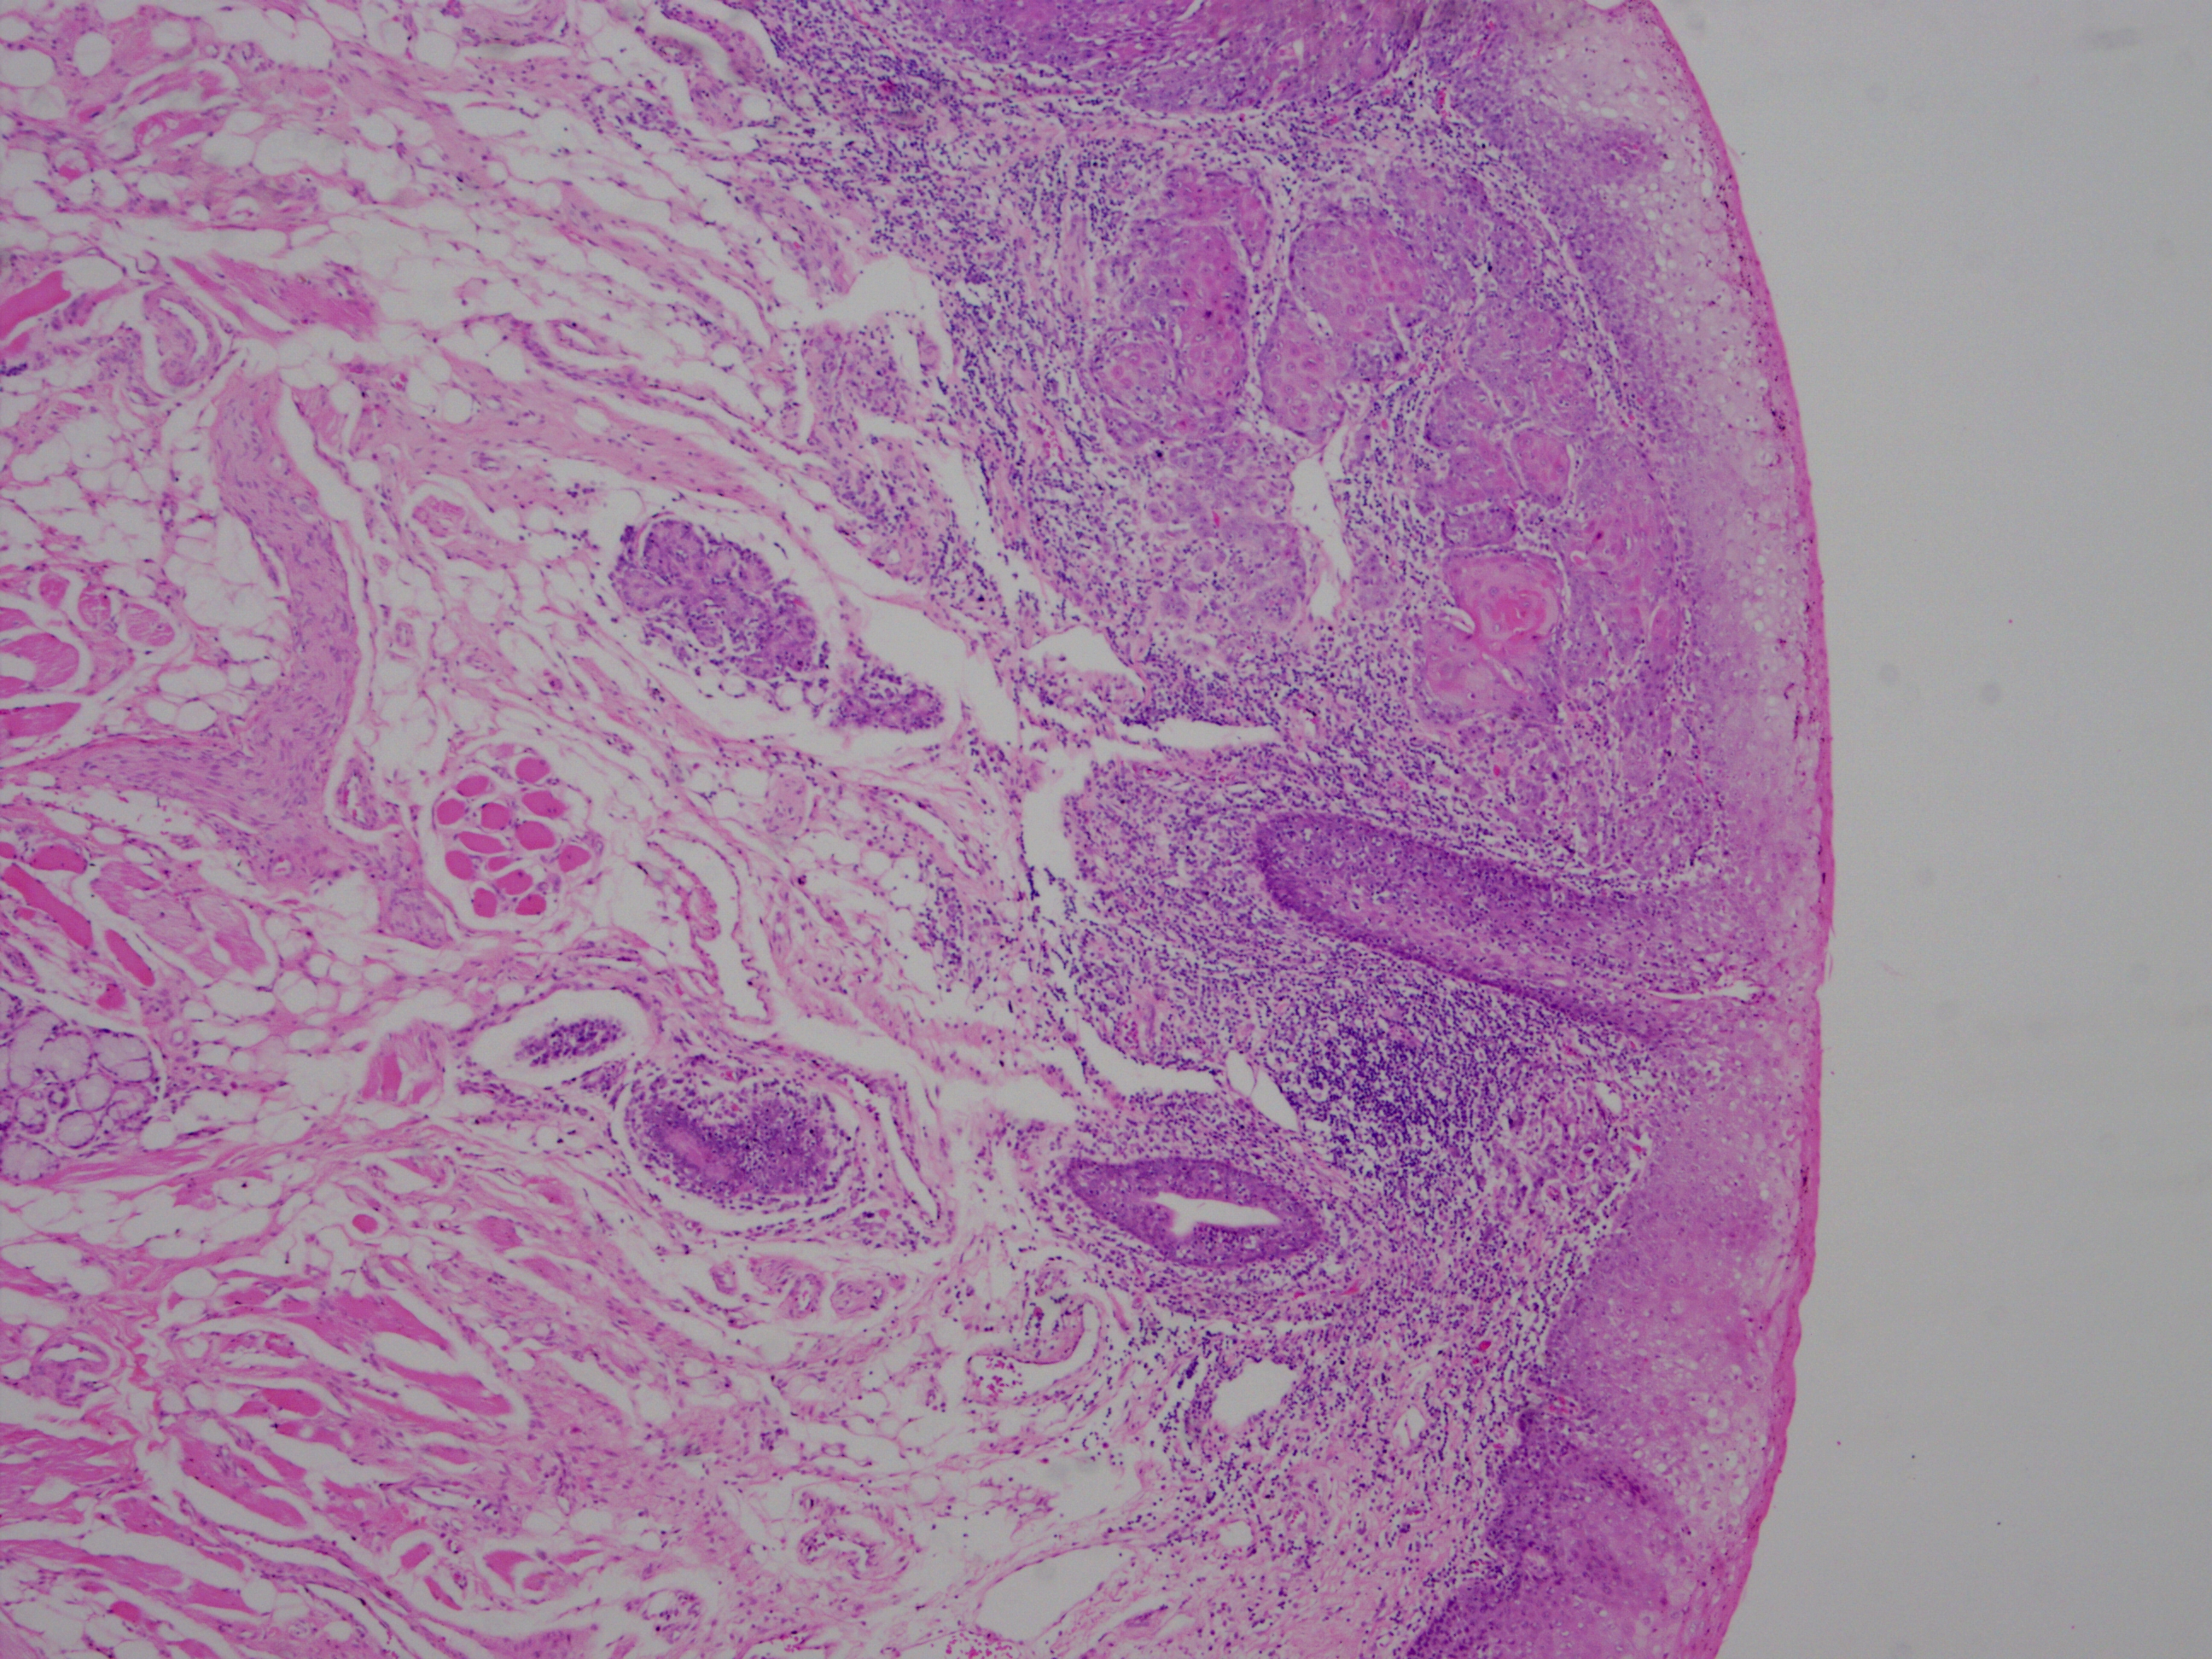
(H&E, 4x objective)
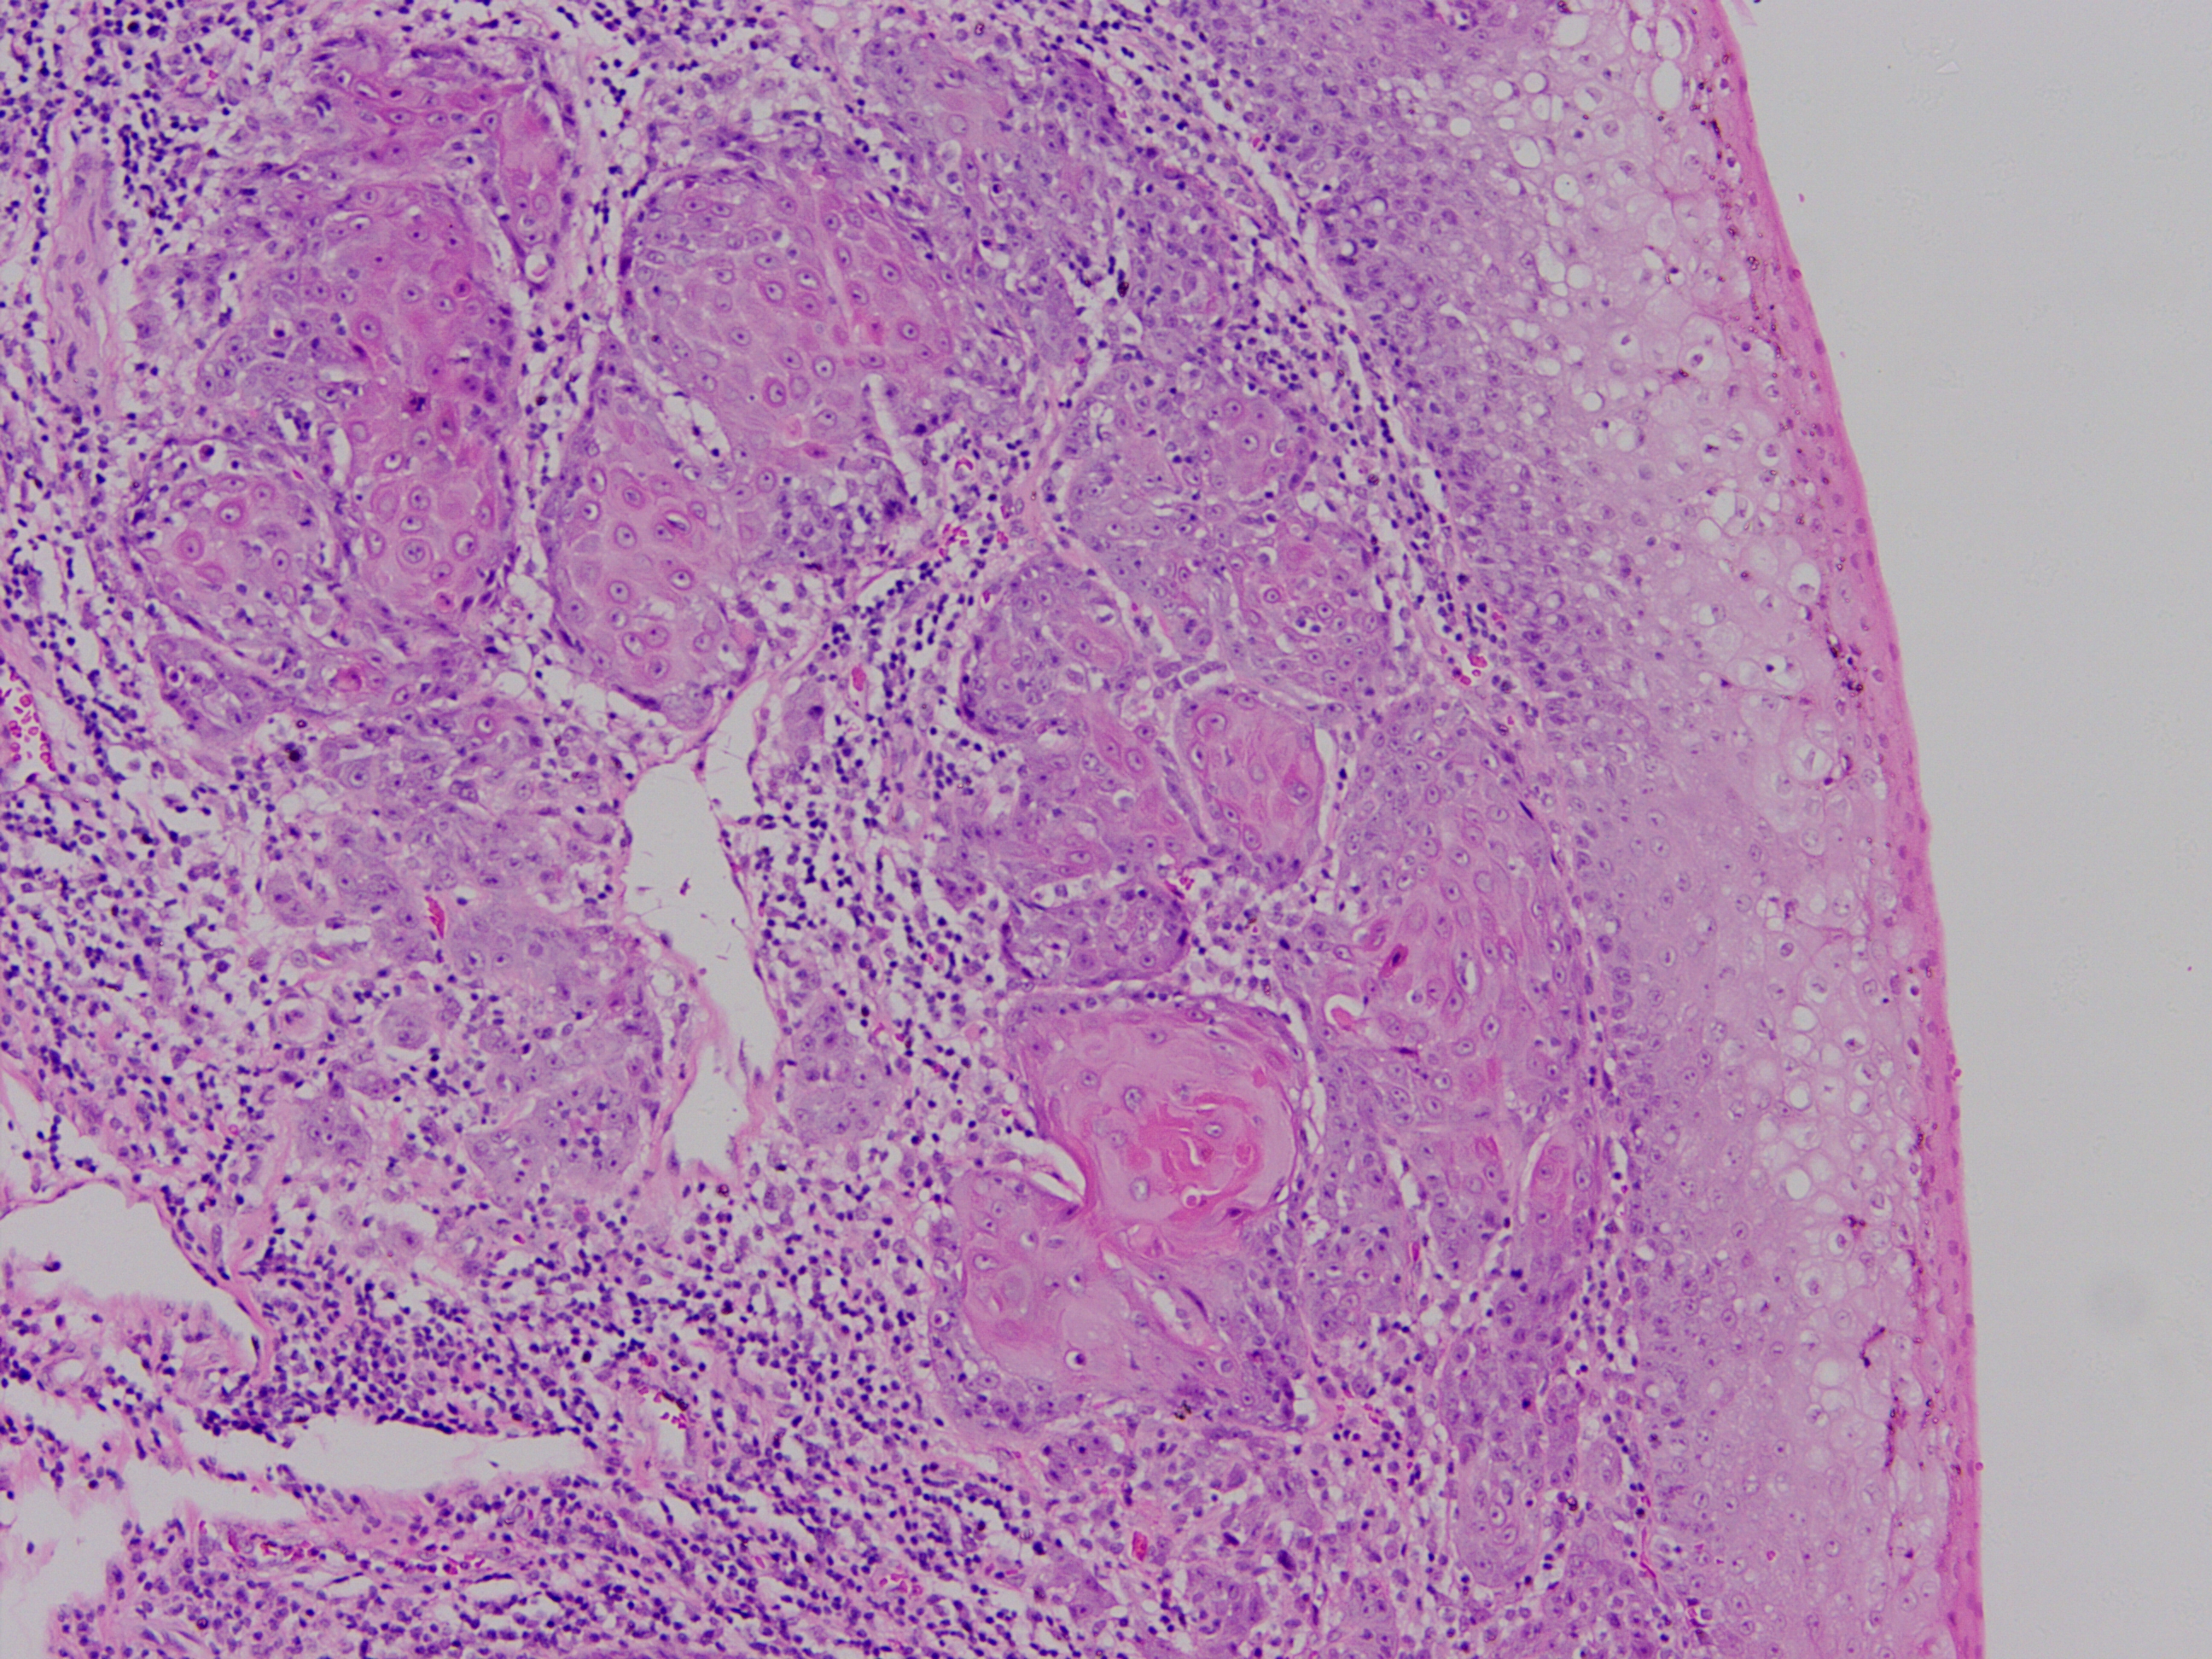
(H&E, 10x objective)
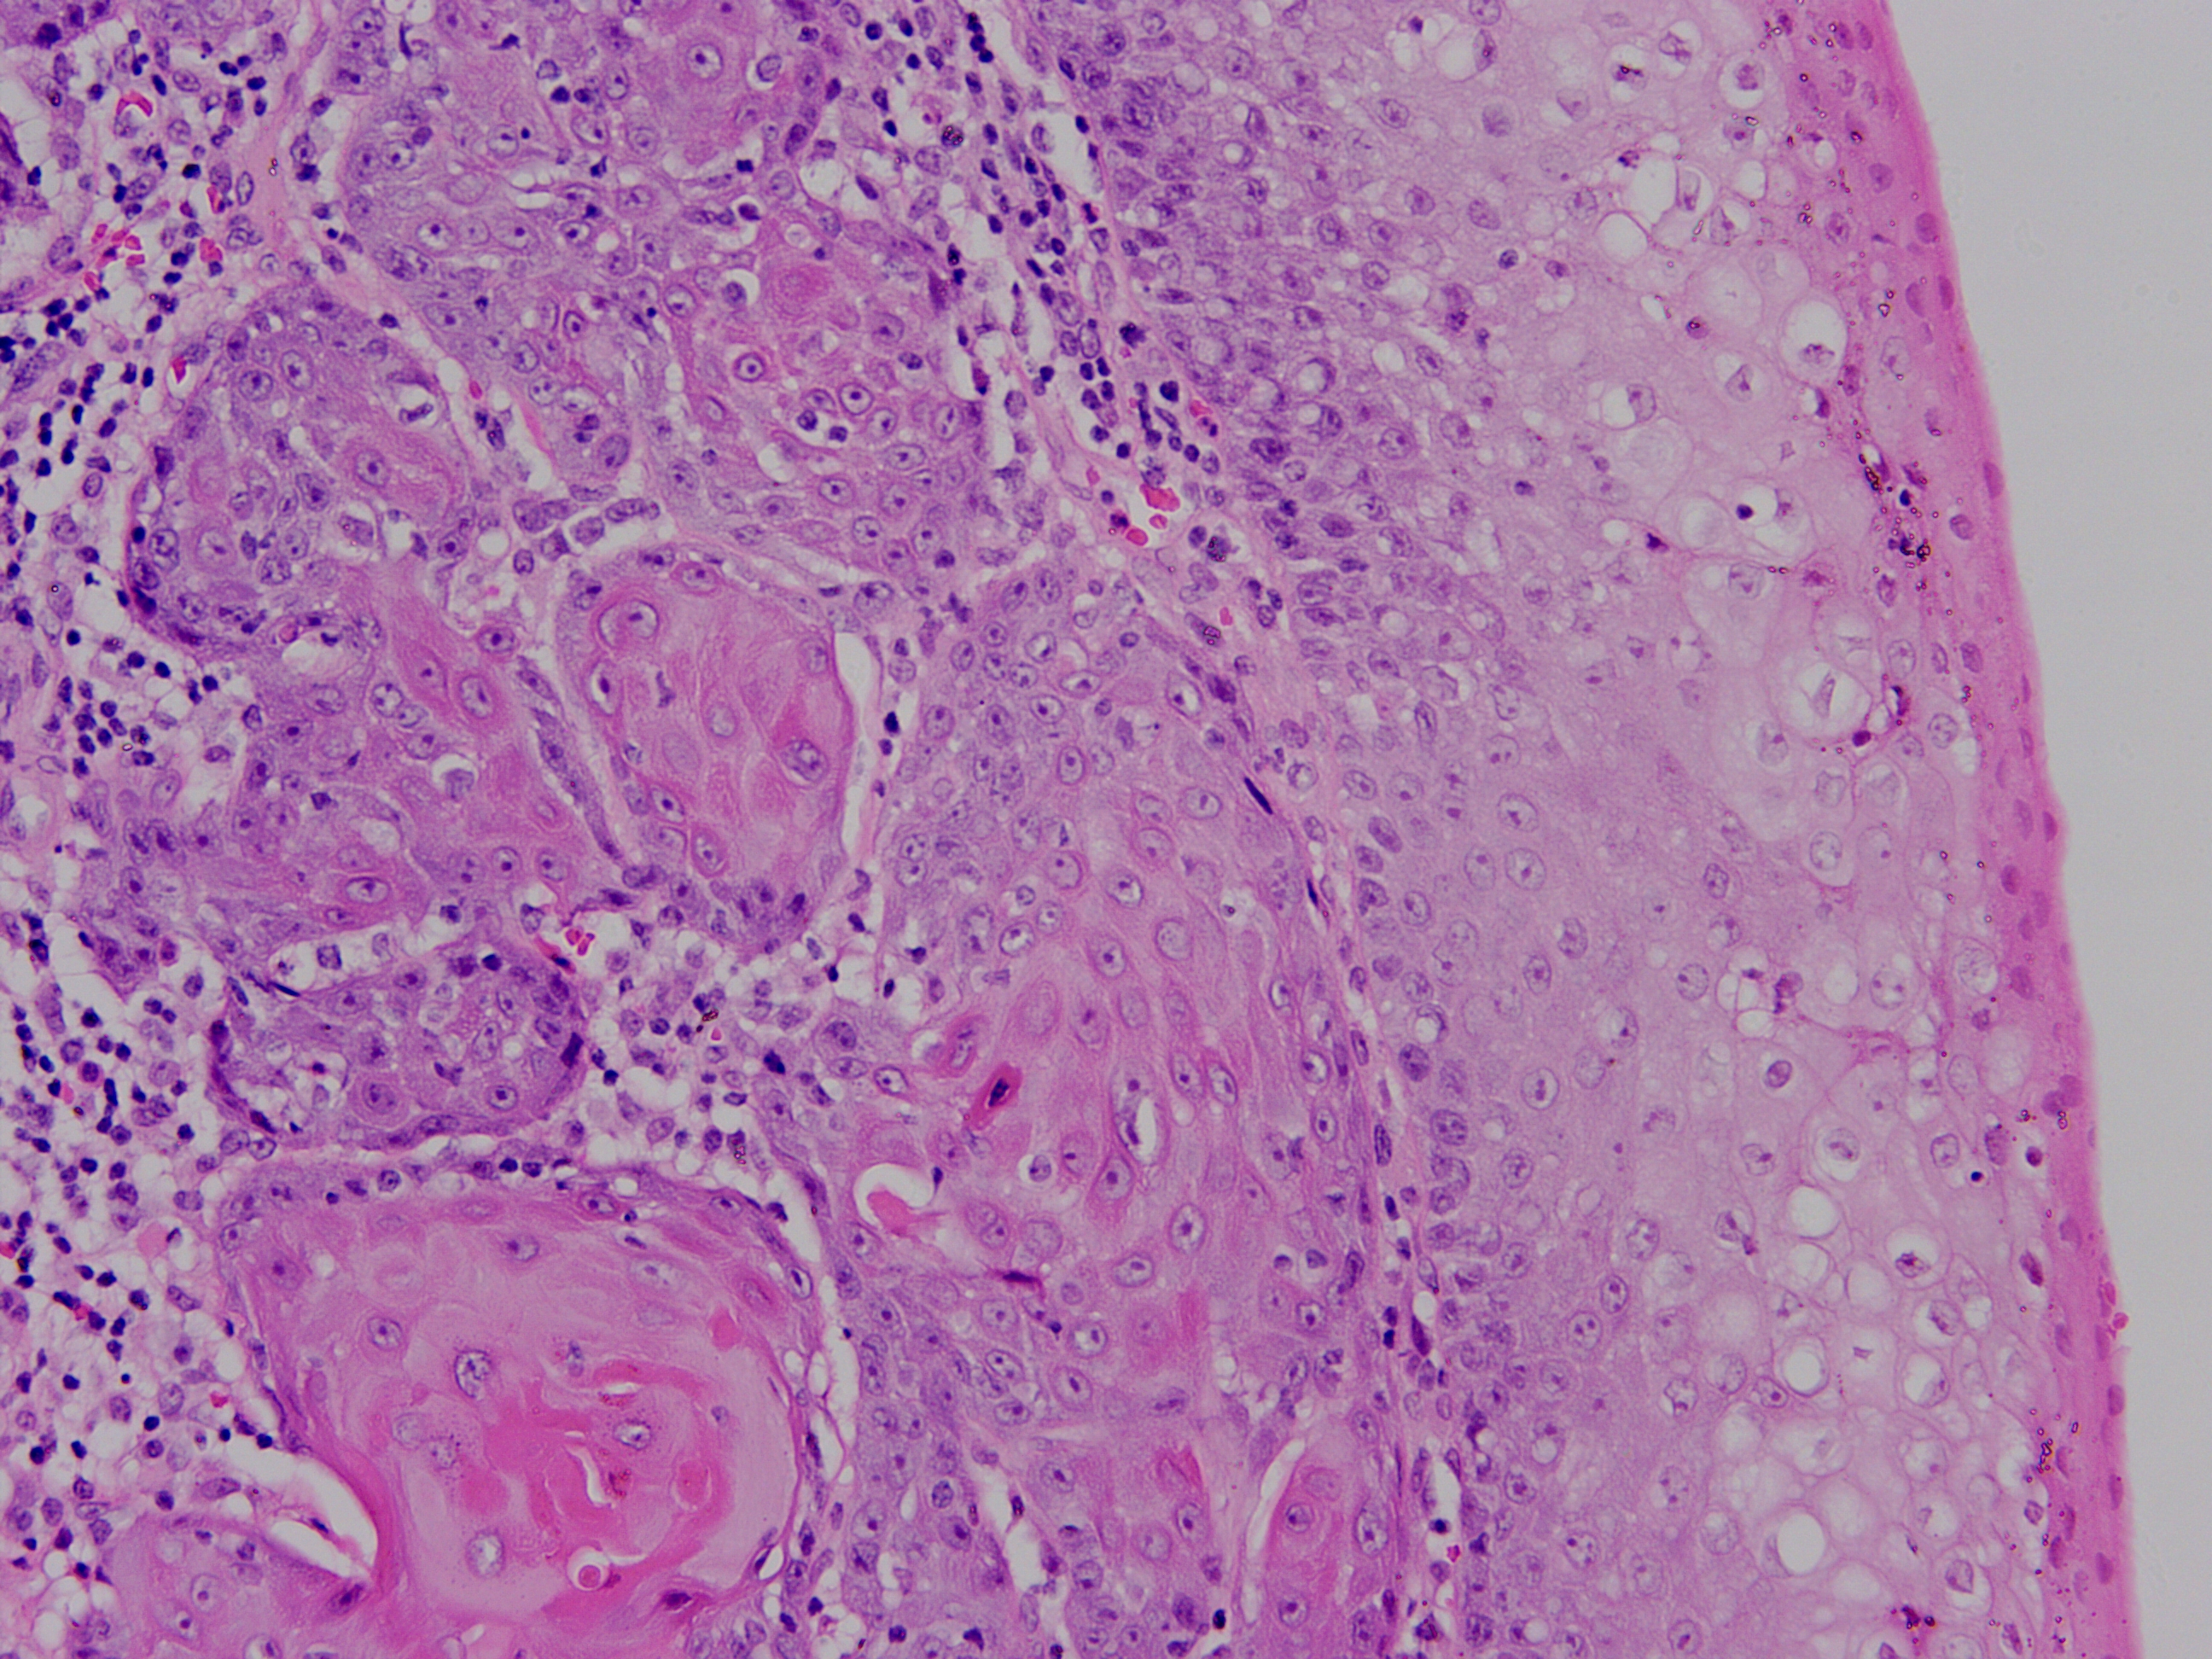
(H&E, 20x objective)
H&E-stained tissue from a patient who had surgery for a lesion of the tongue. The photos show the lesion.
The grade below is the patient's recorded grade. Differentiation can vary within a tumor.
{
  "diagnosis": "squamous cell carcinoma",
  "differentiation": "moderately differentiated"
}